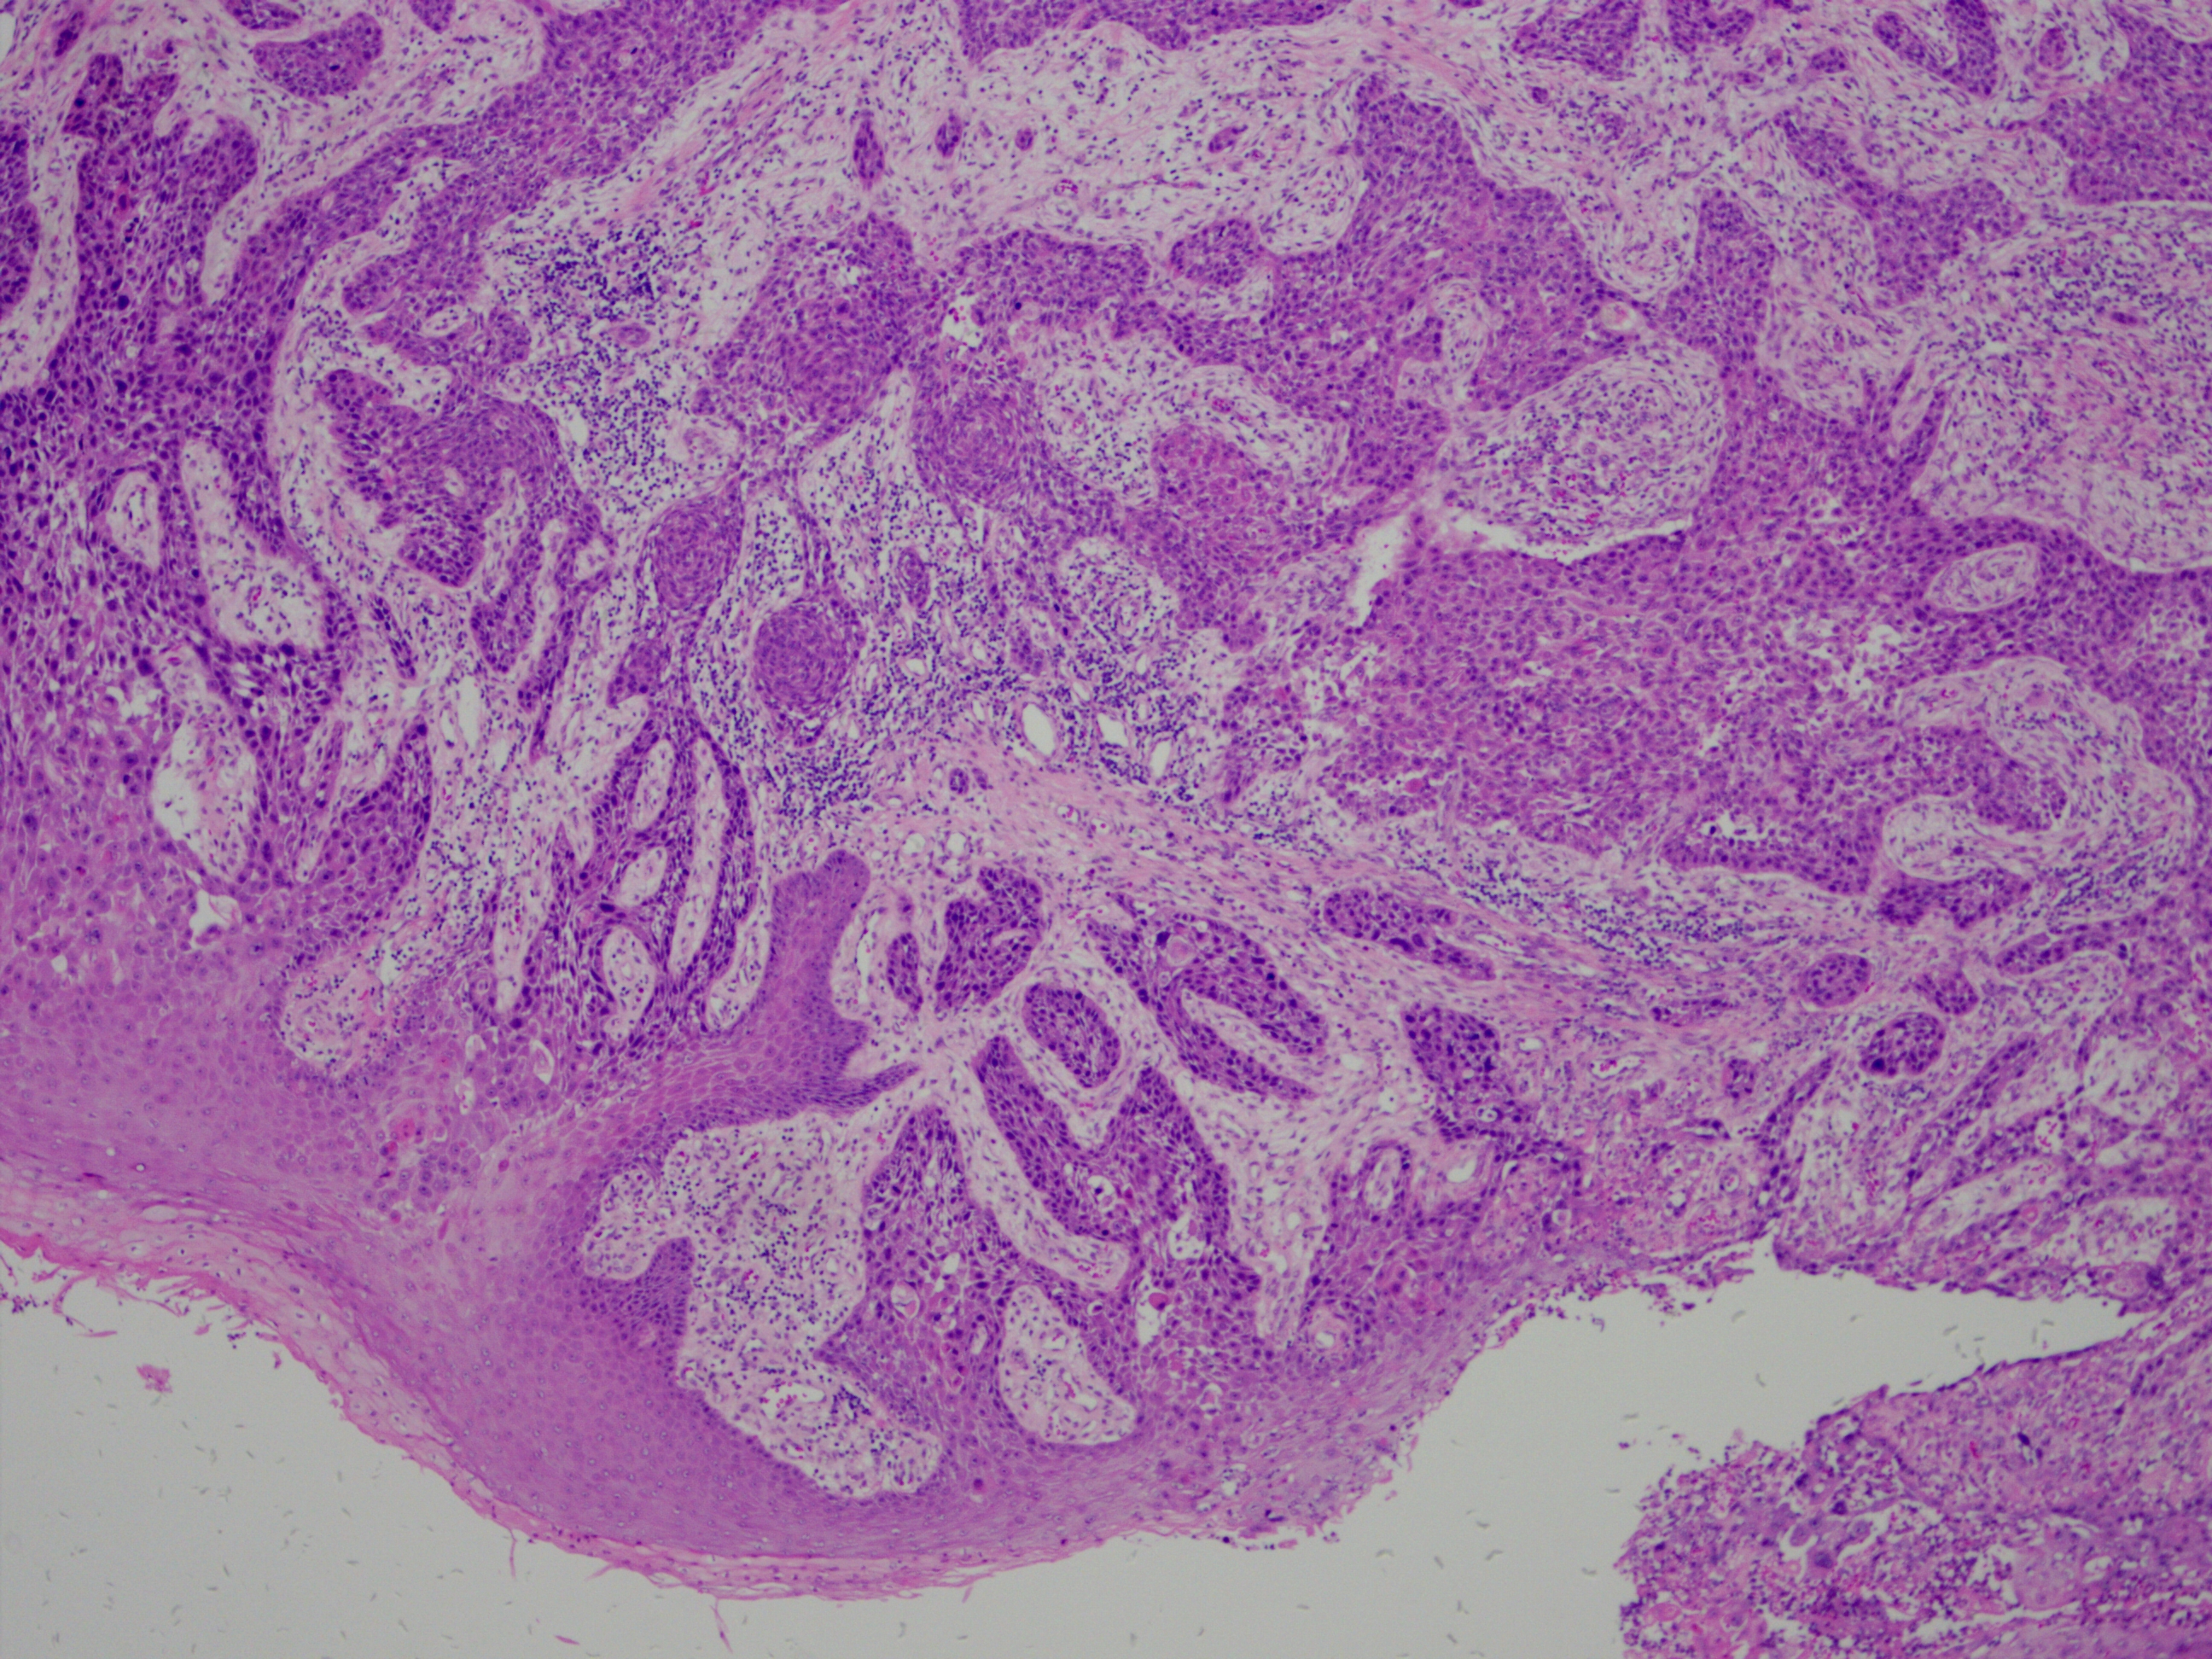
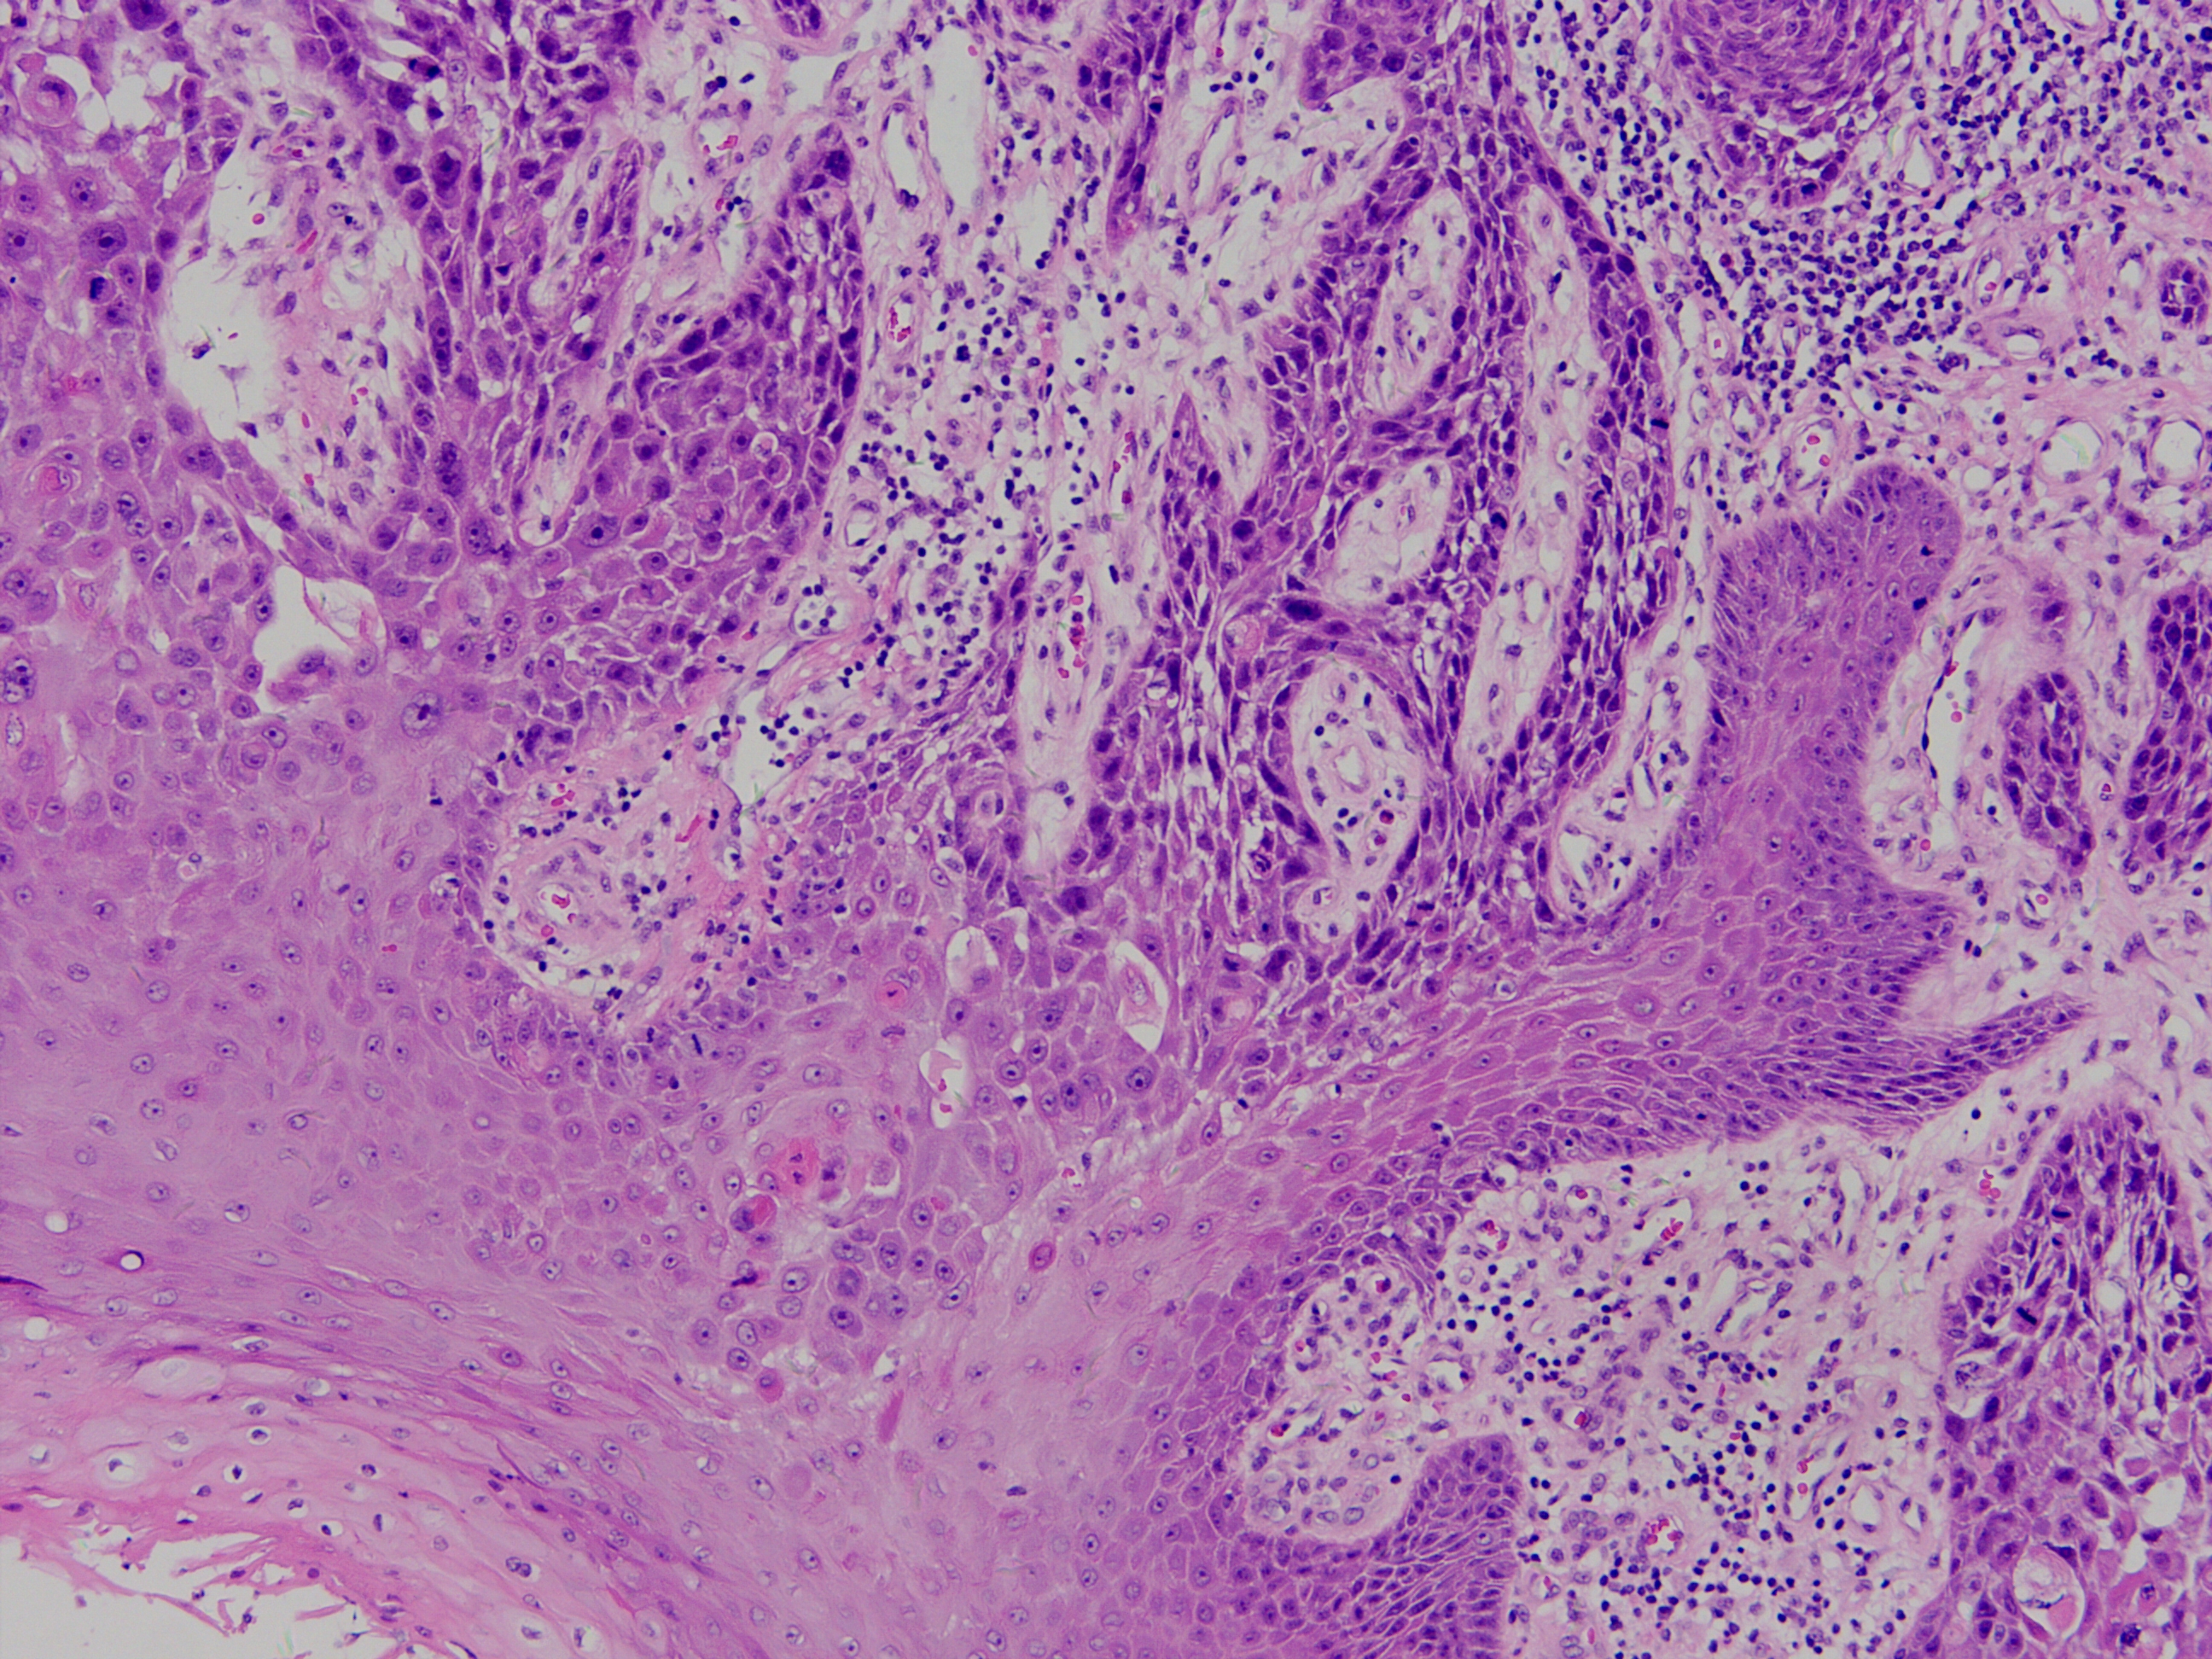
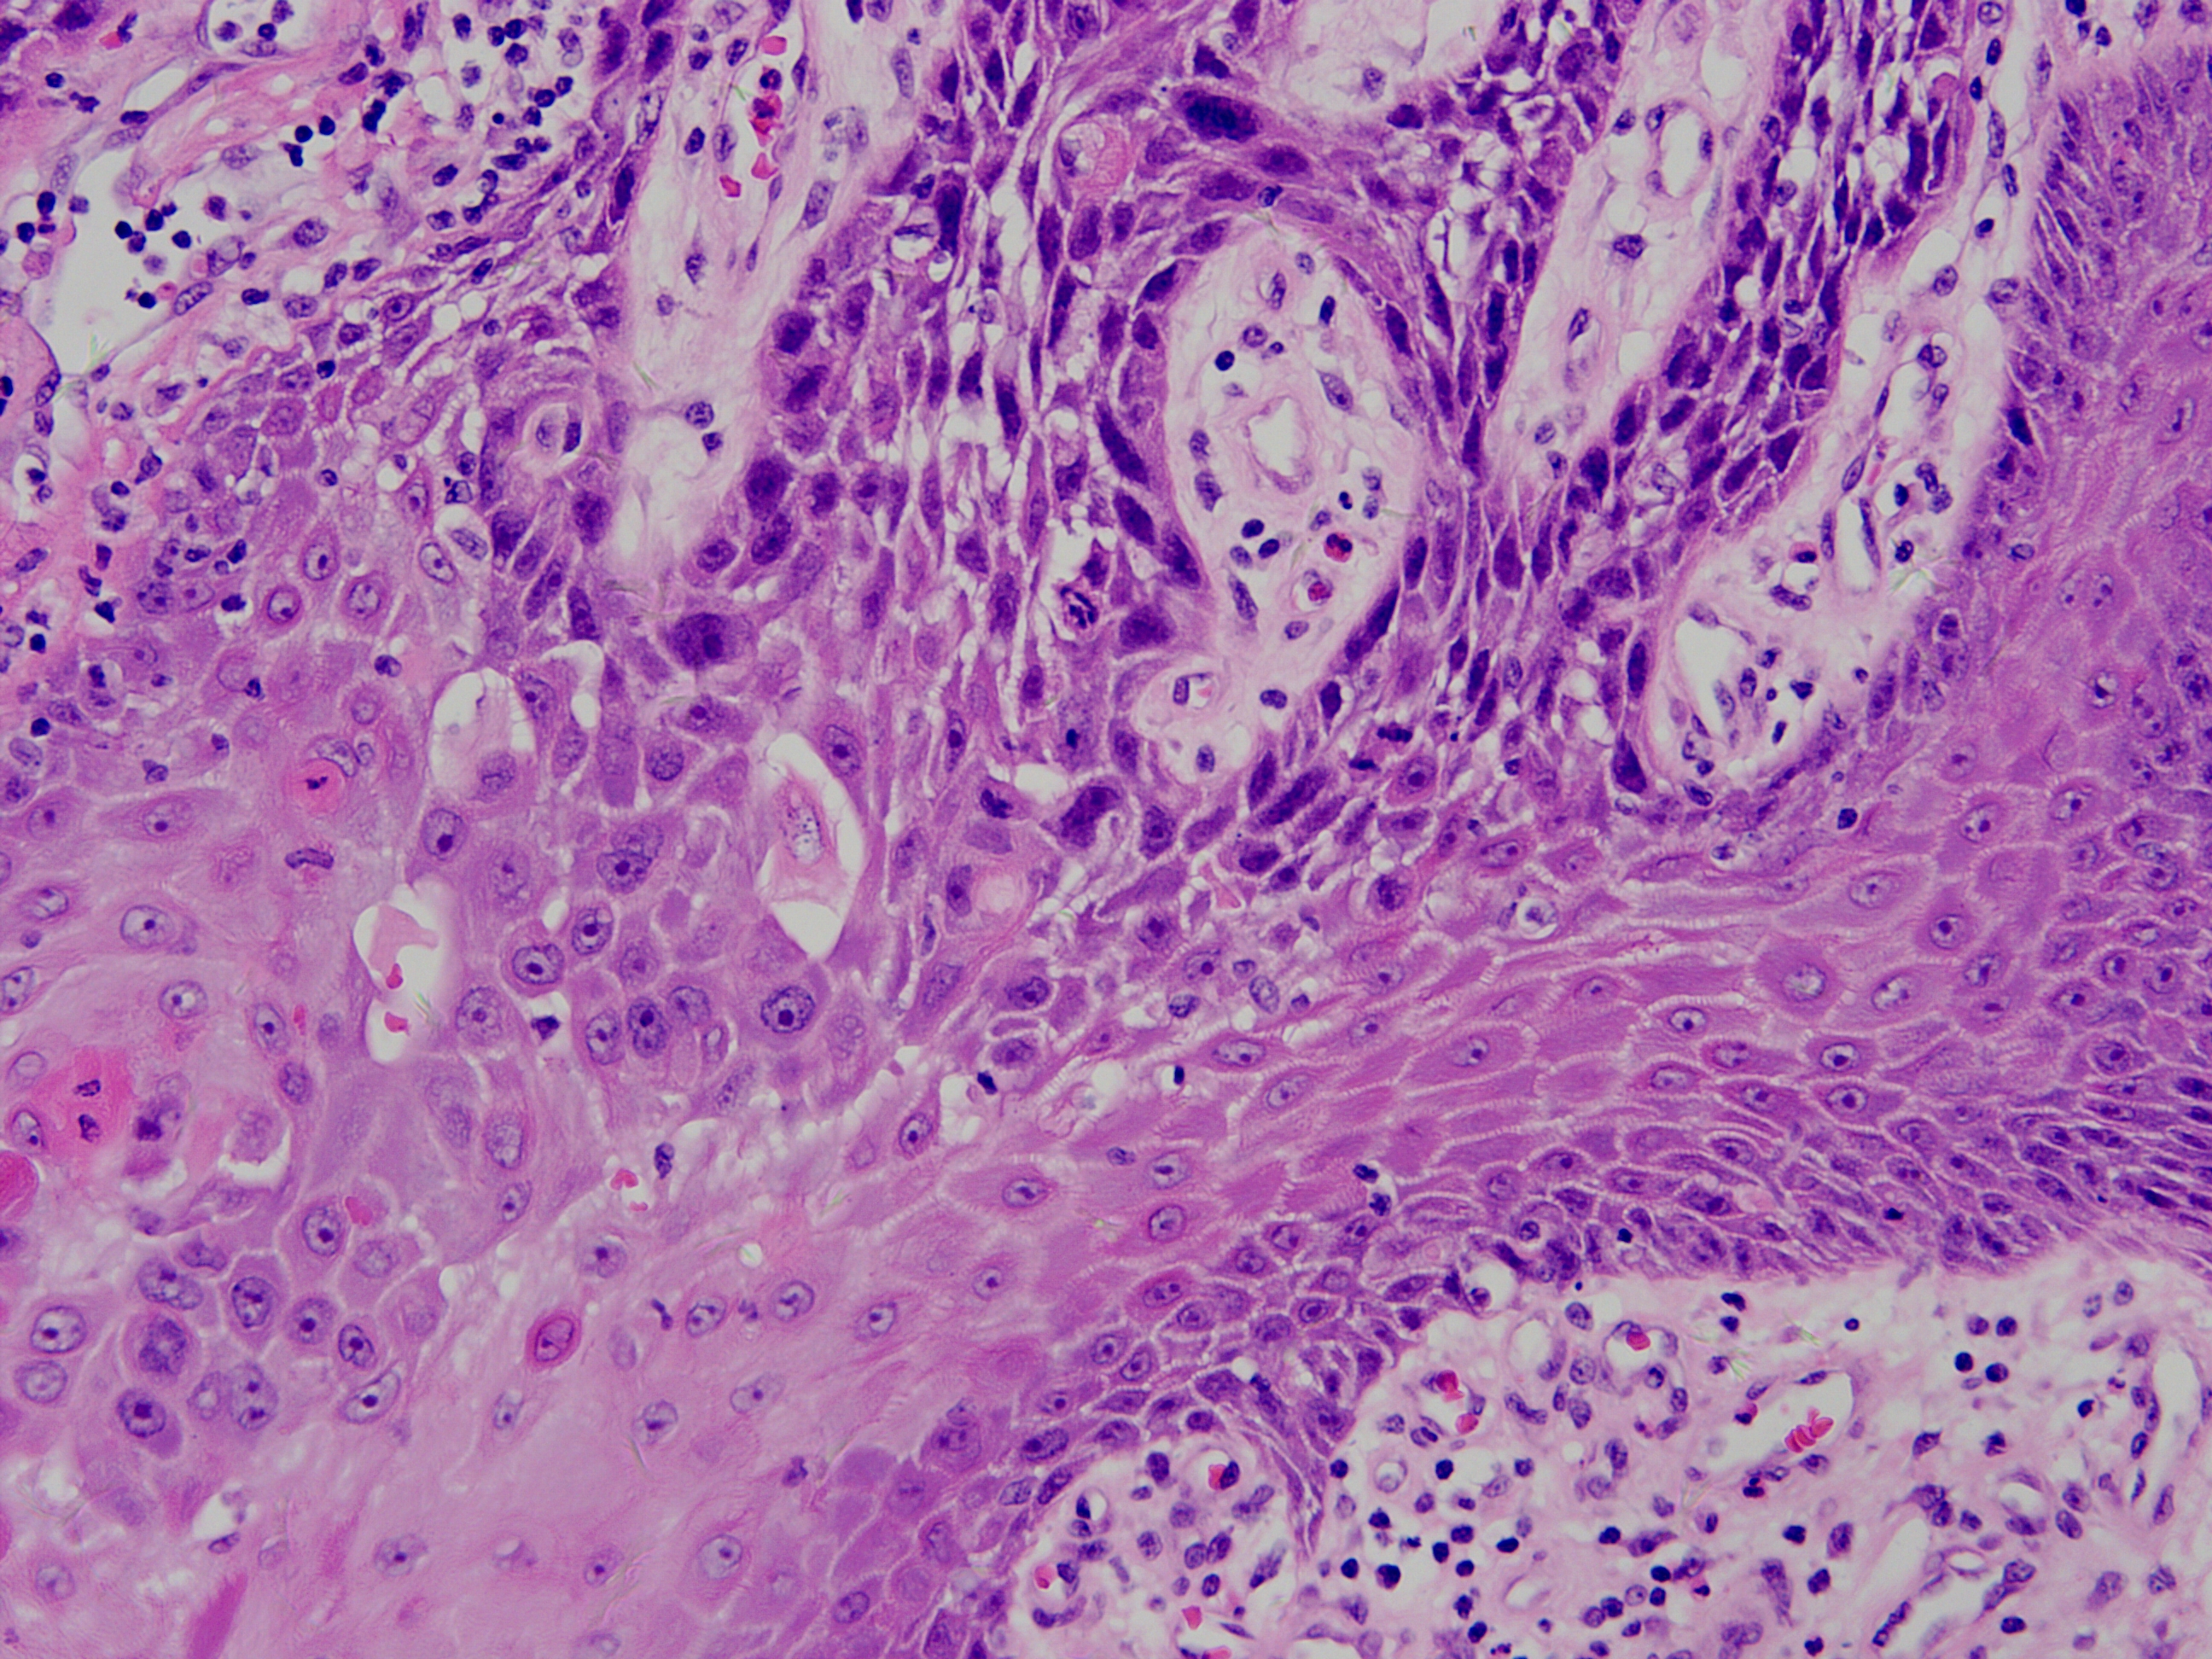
H&E section from the tongue showing the tumor at ×40, ×100 and ×200, in that order.
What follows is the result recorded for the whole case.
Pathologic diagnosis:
Well differentiated squamous cell carcinoma of the tongue.